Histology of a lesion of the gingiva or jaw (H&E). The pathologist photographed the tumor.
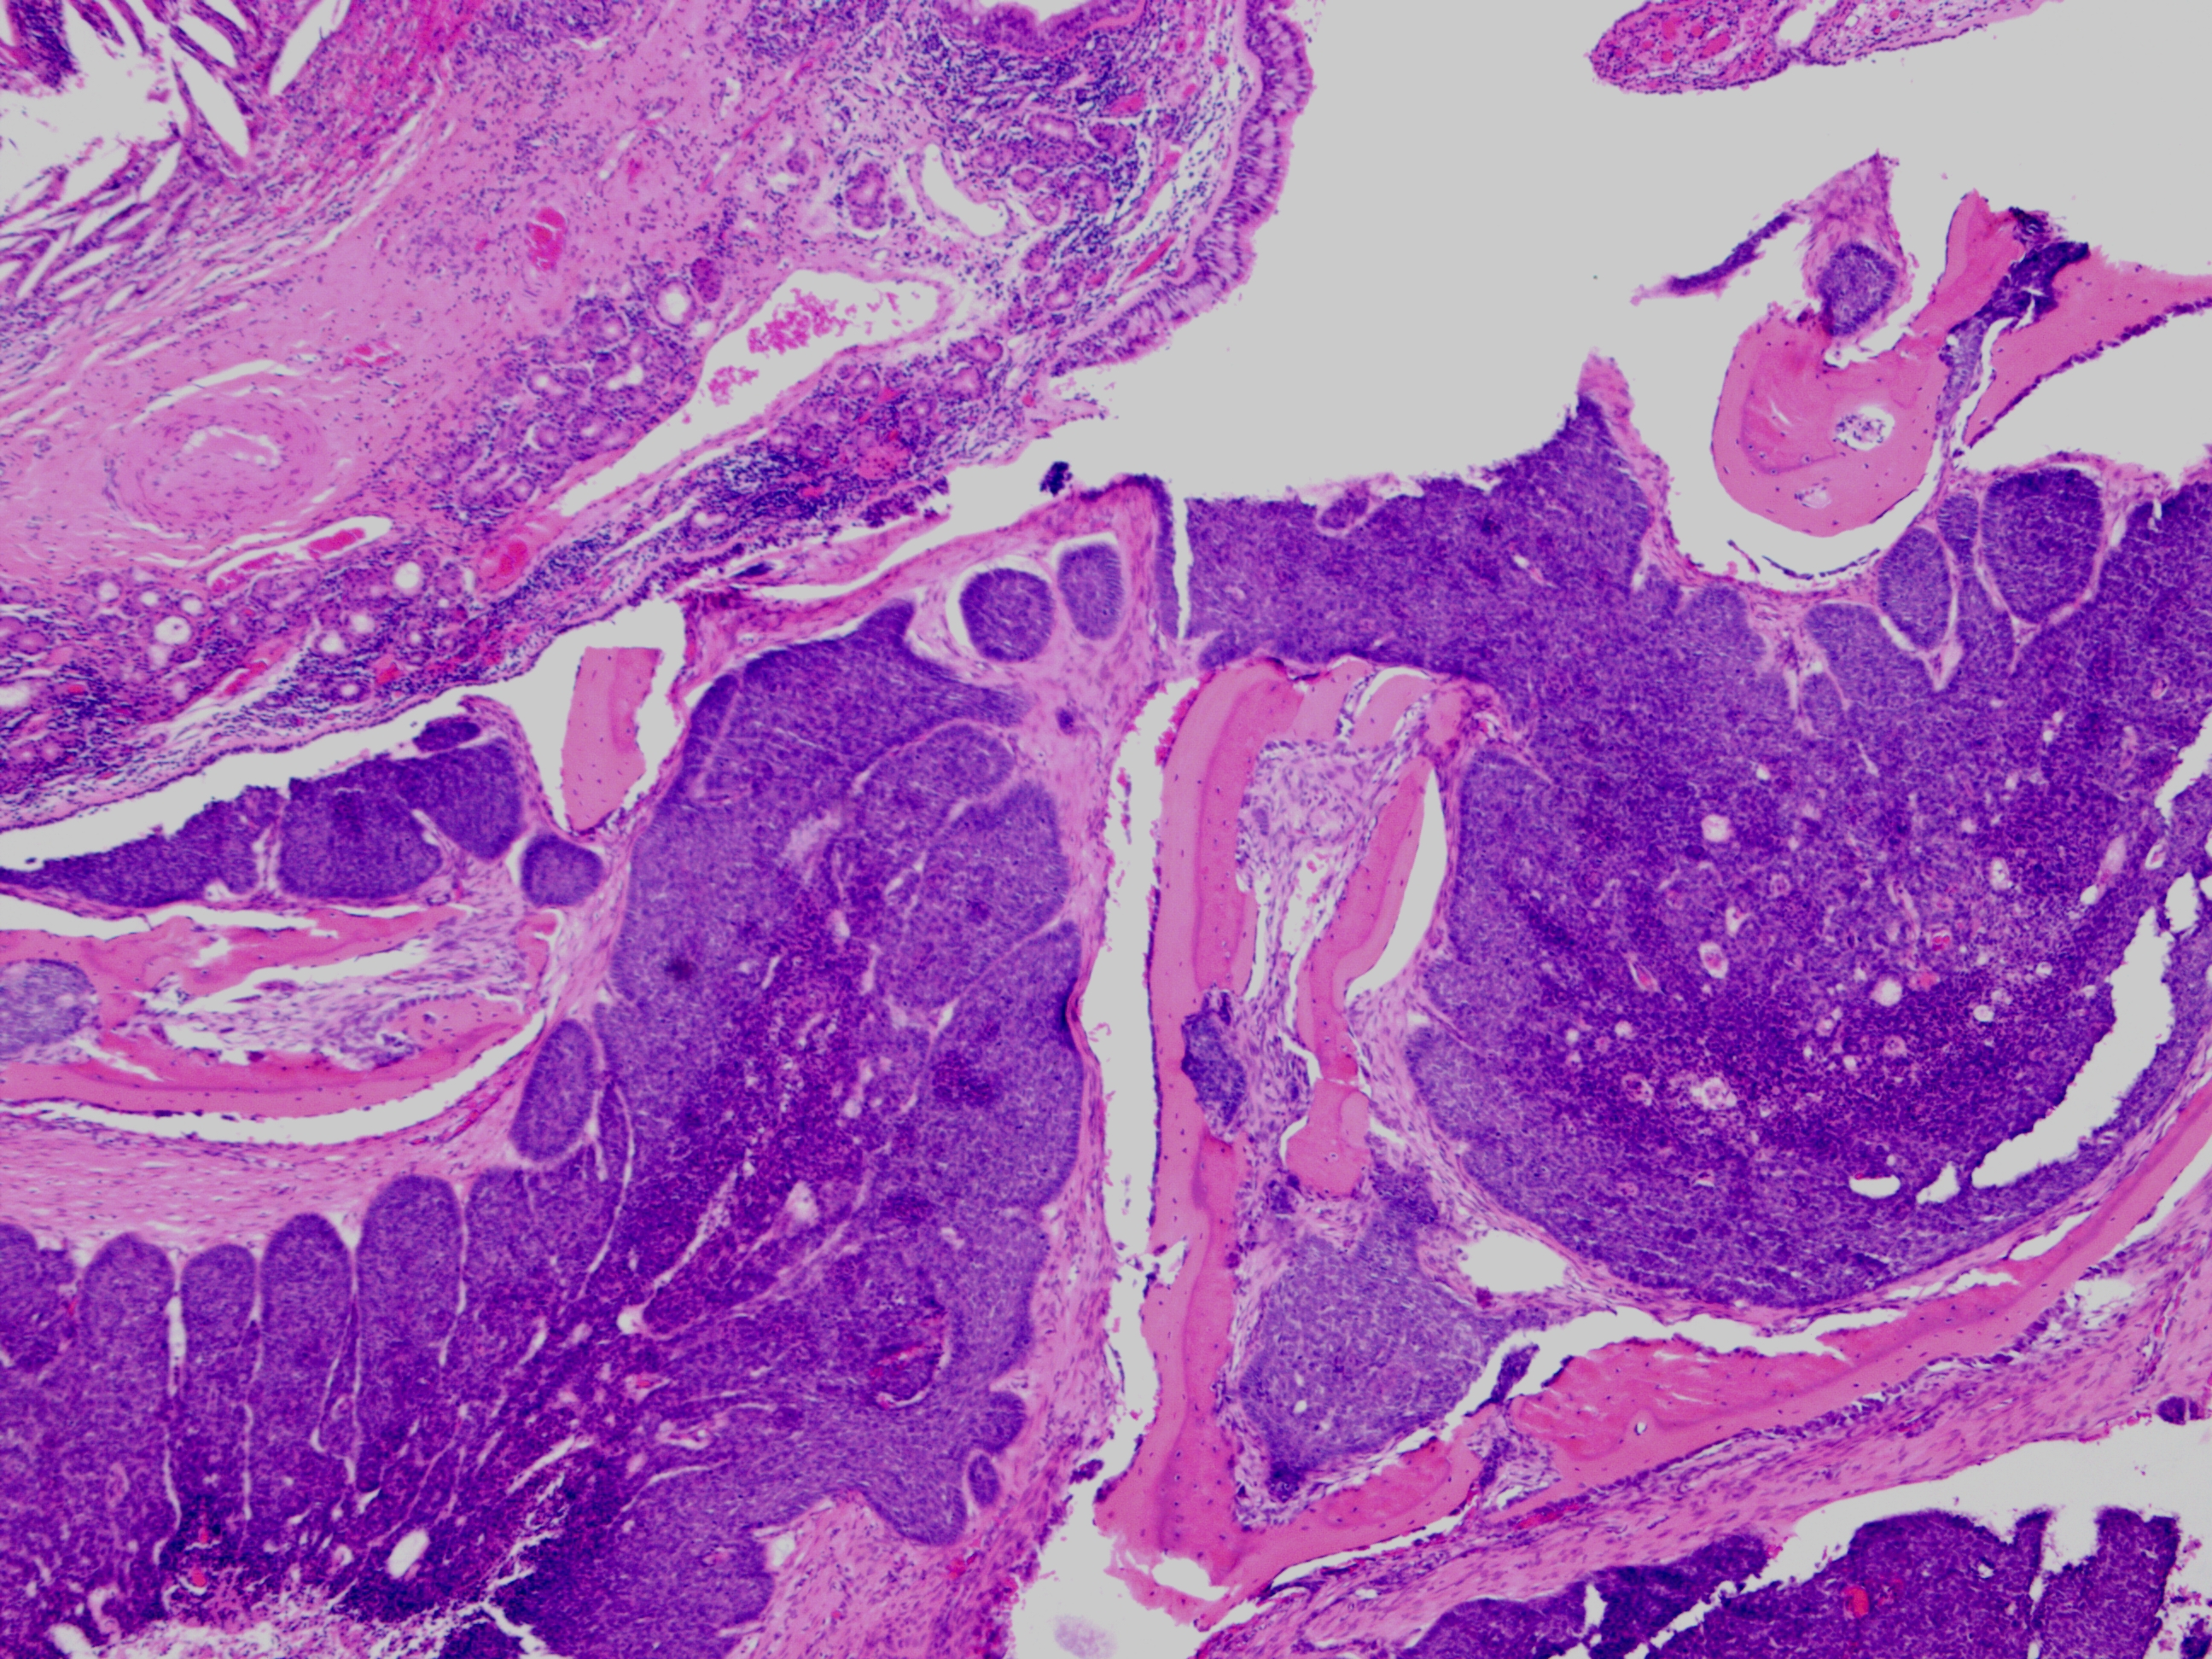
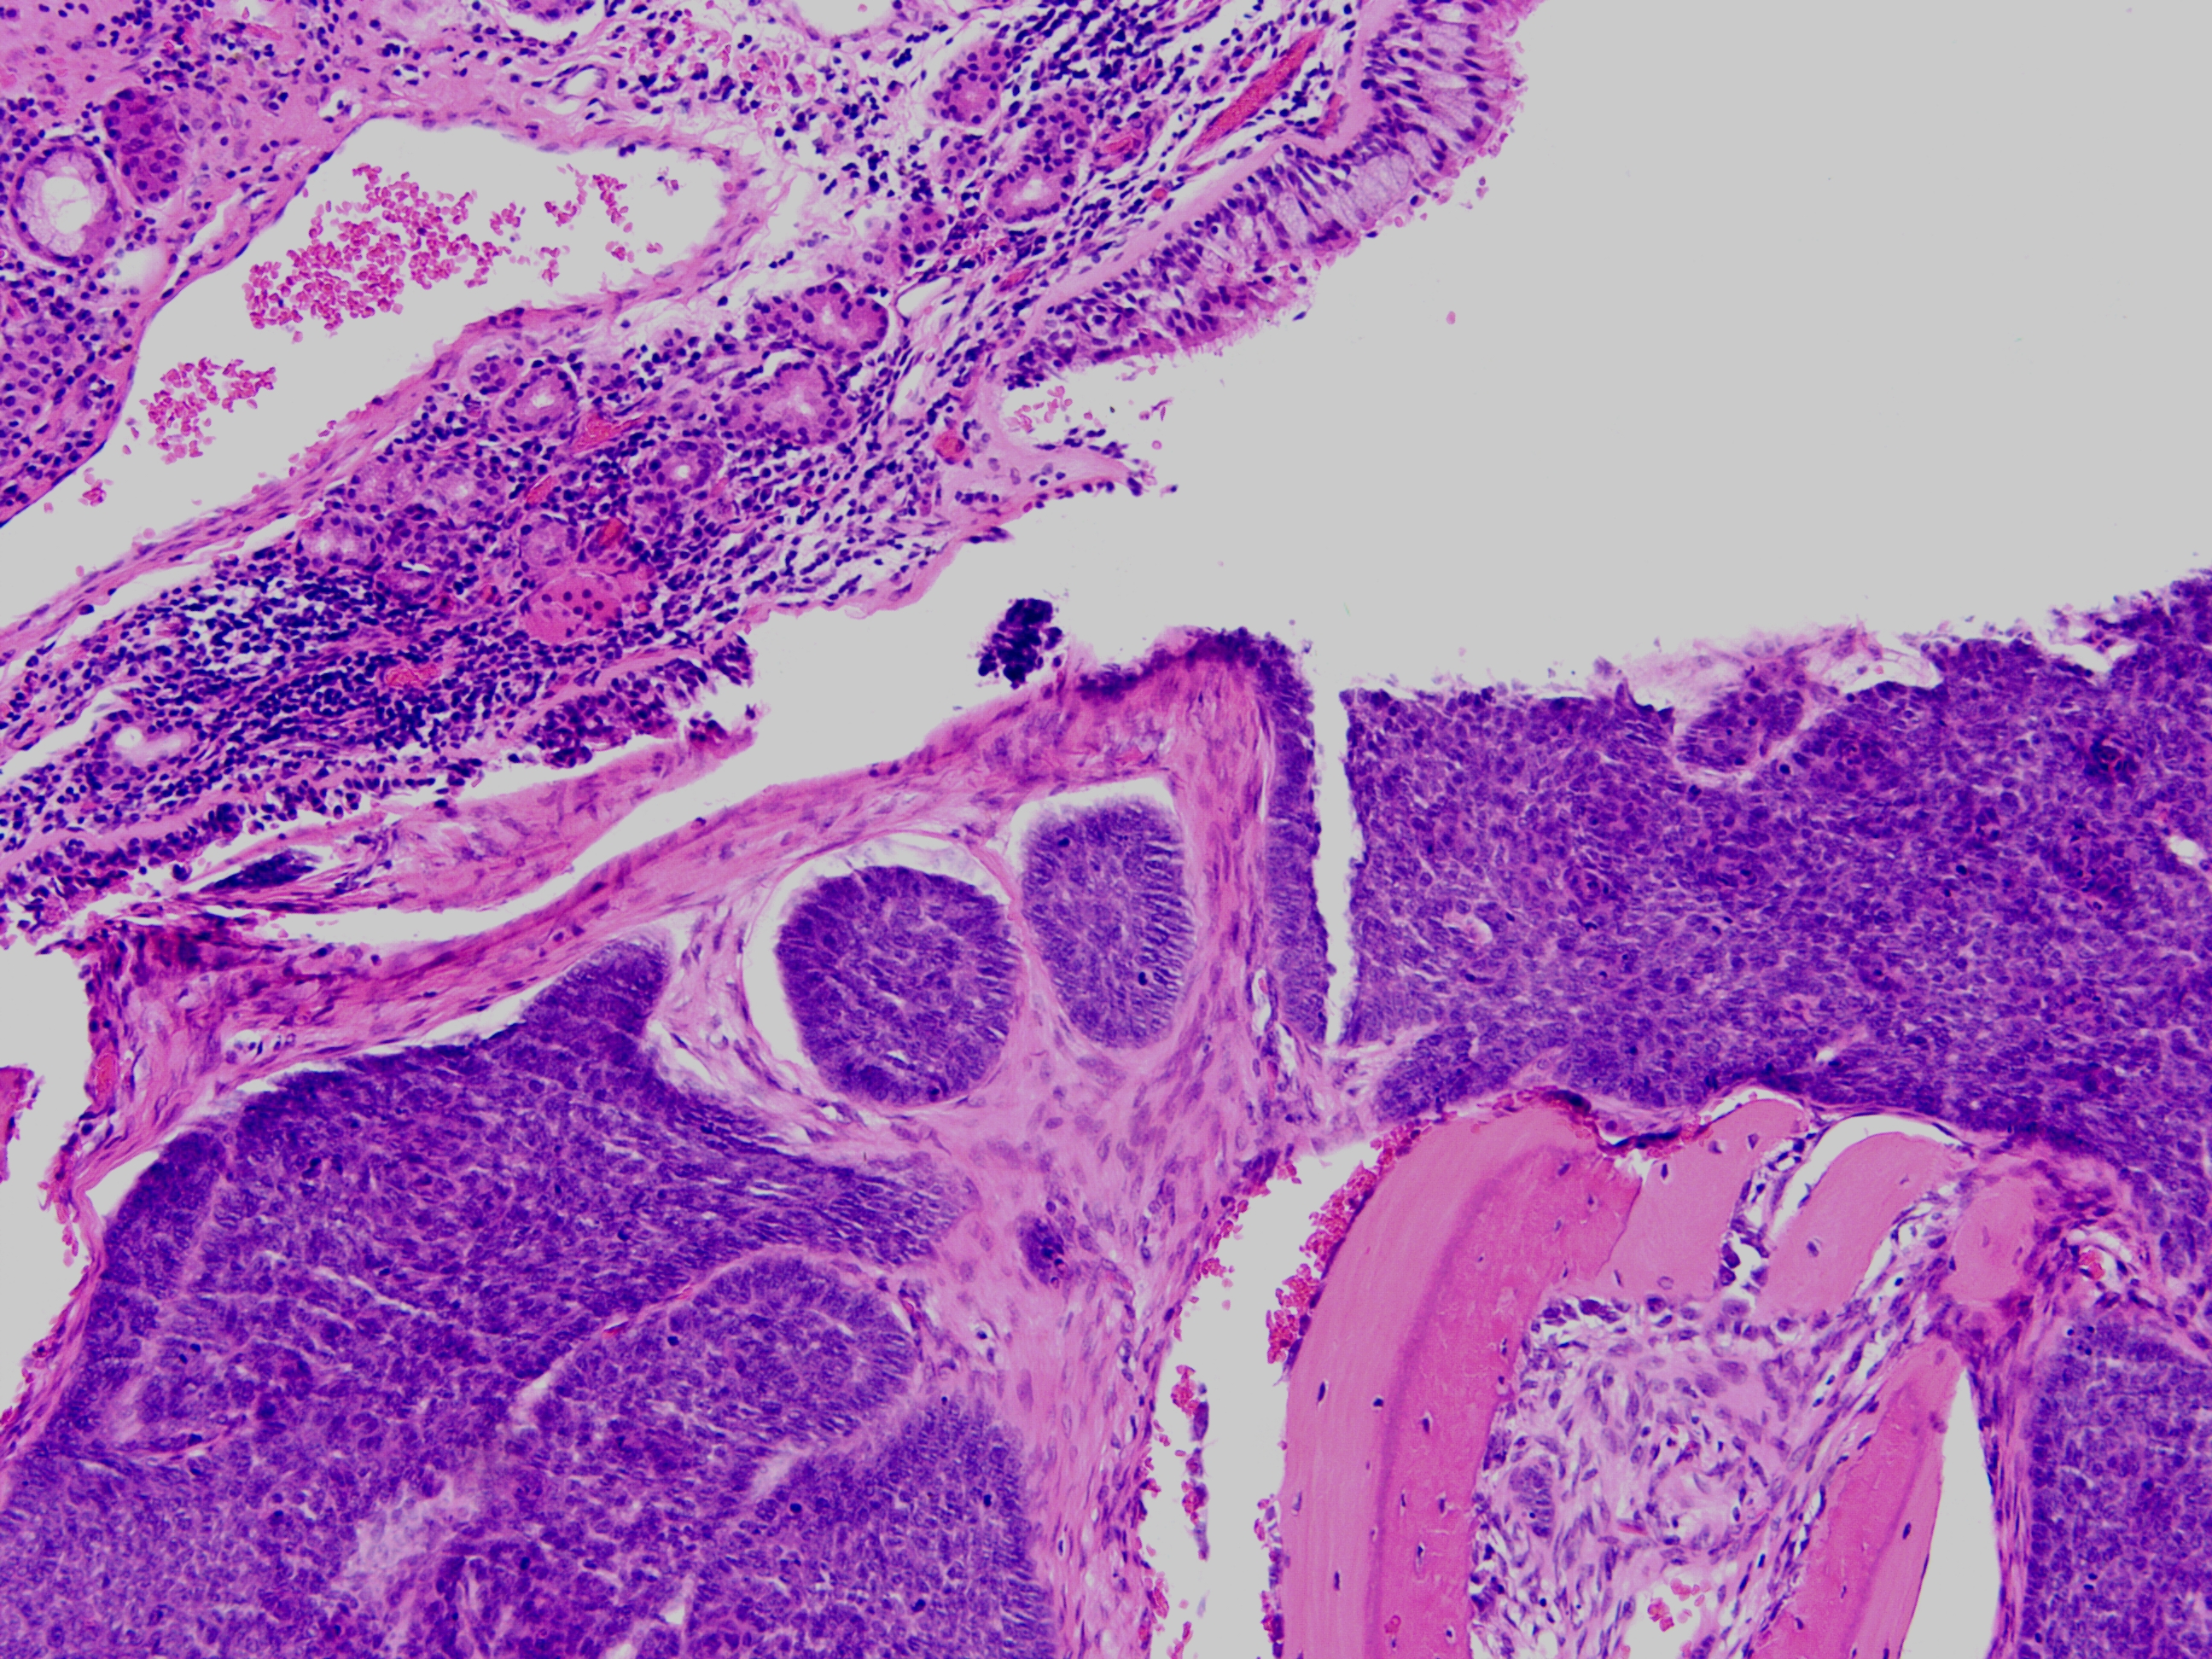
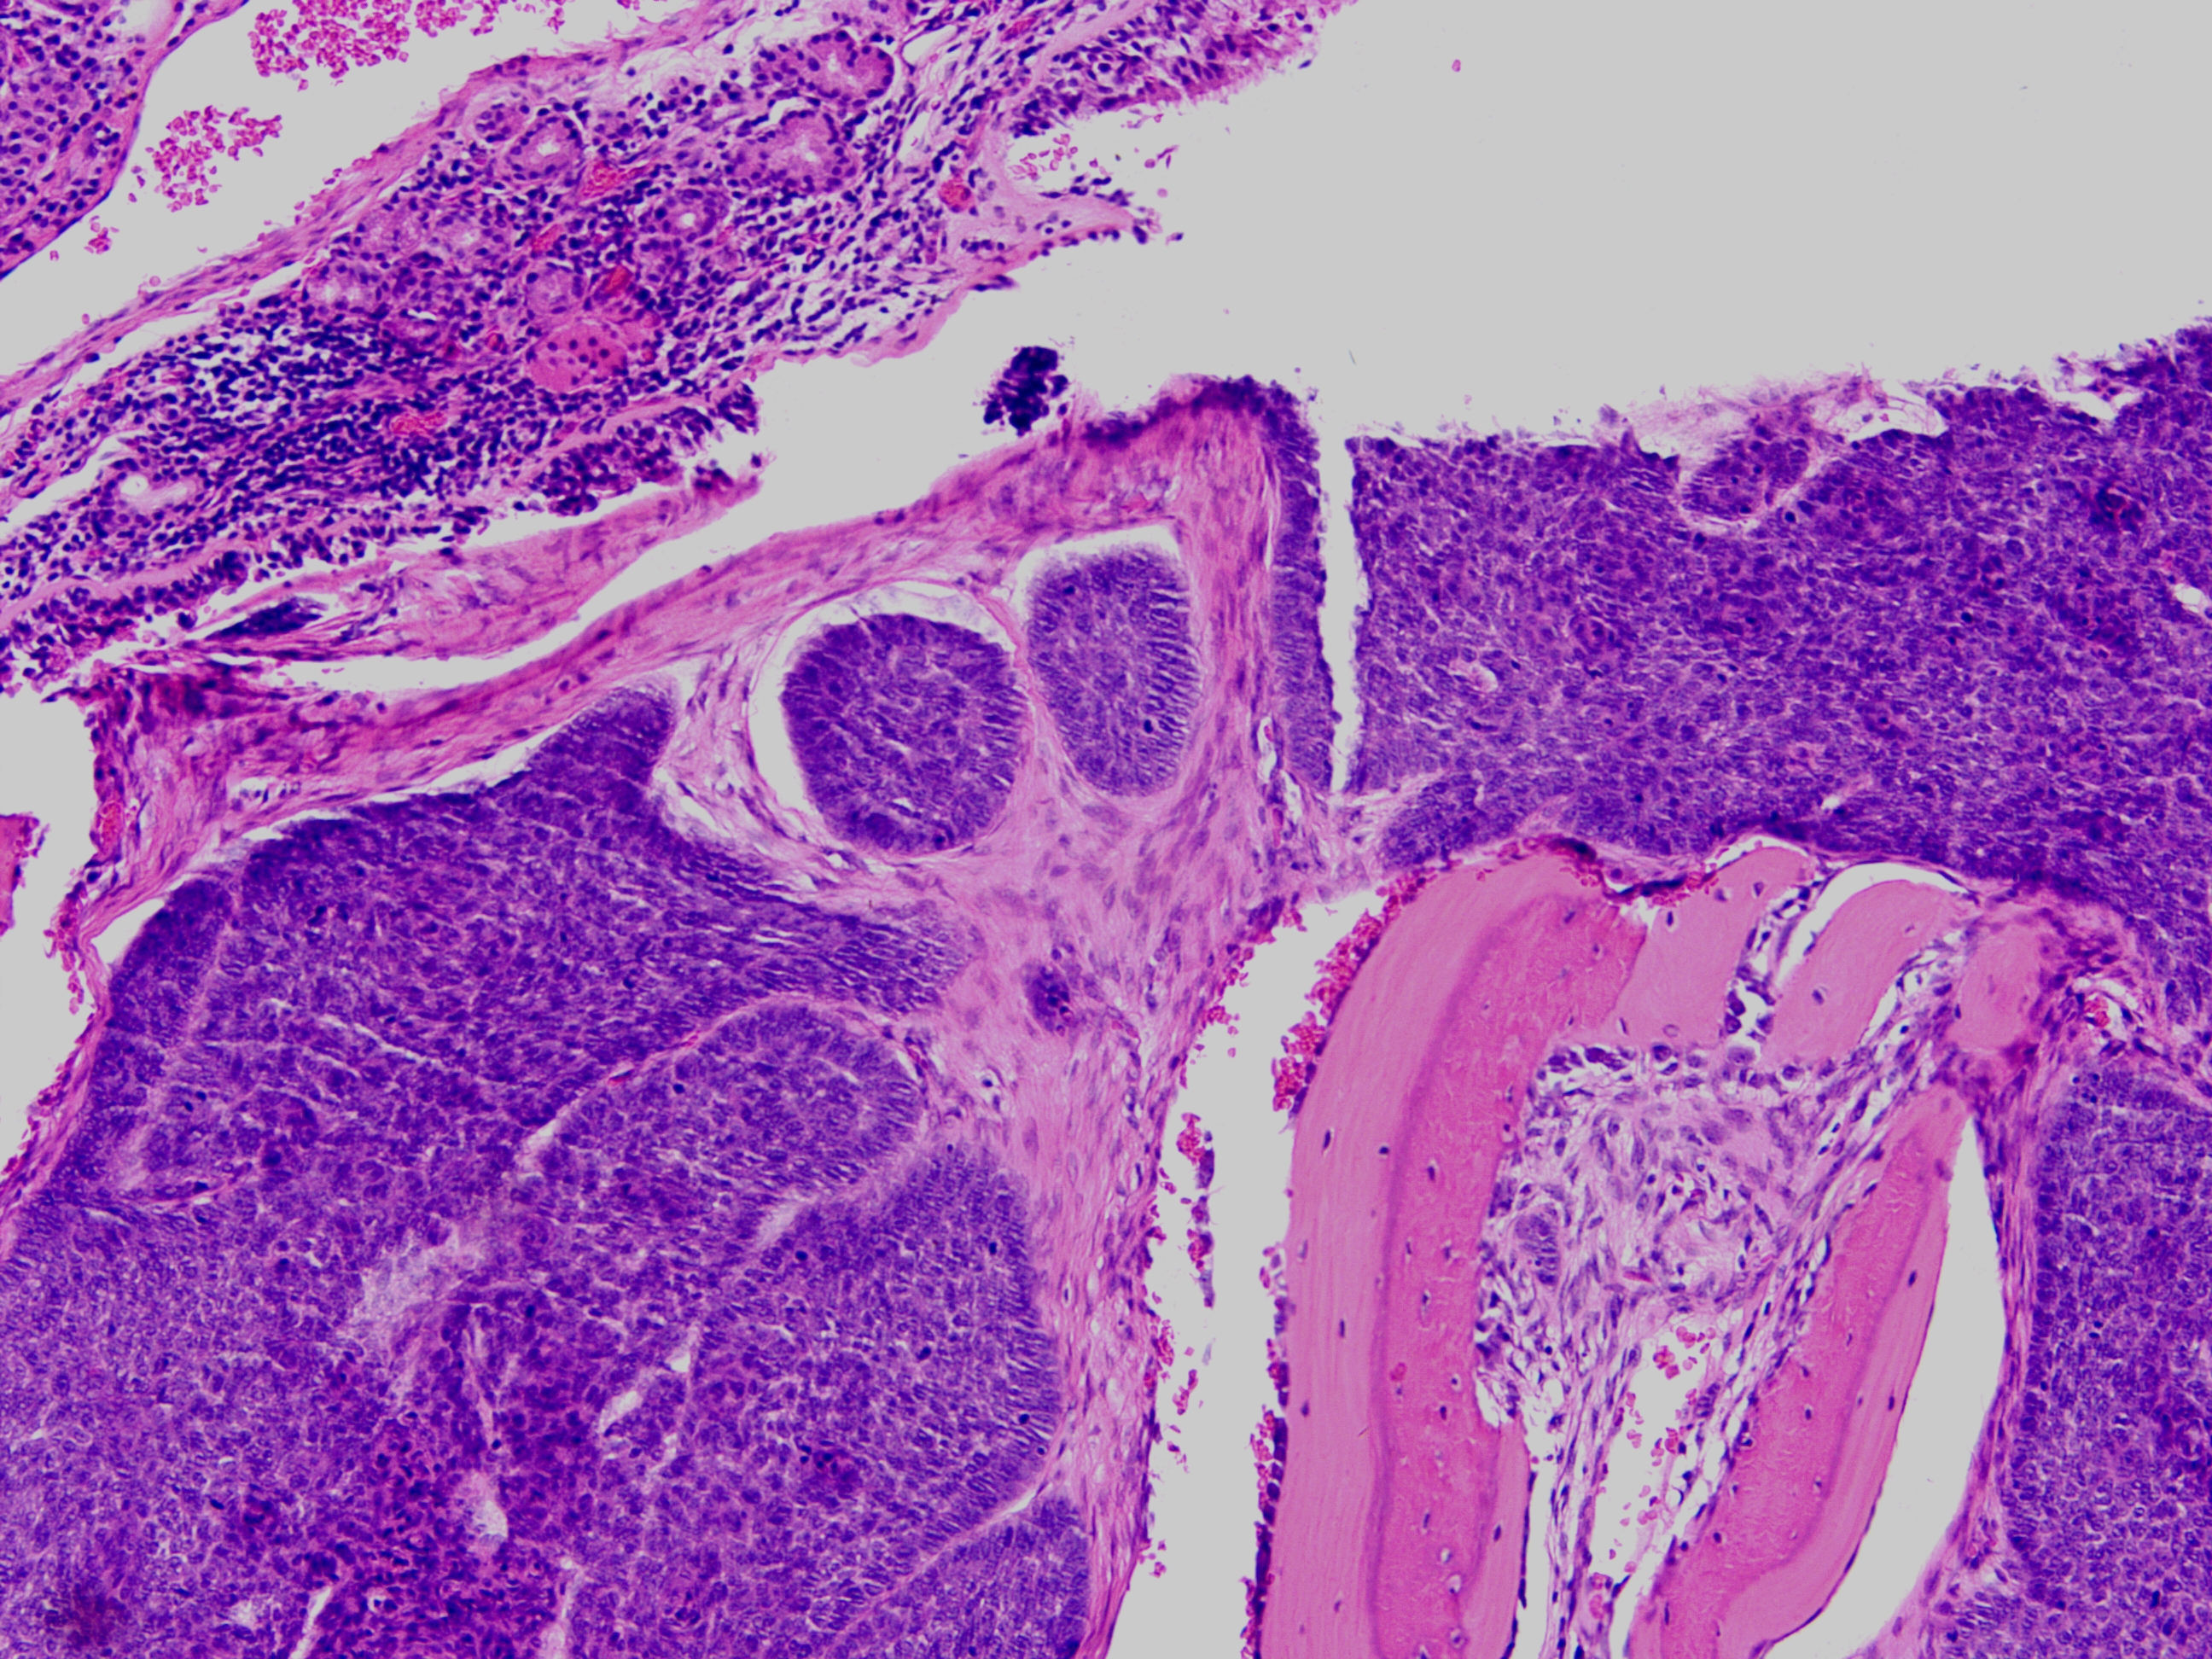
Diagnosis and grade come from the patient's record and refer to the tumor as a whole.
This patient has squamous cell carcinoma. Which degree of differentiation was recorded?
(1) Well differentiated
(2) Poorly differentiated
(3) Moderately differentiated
Poorly differentiated (option 2).